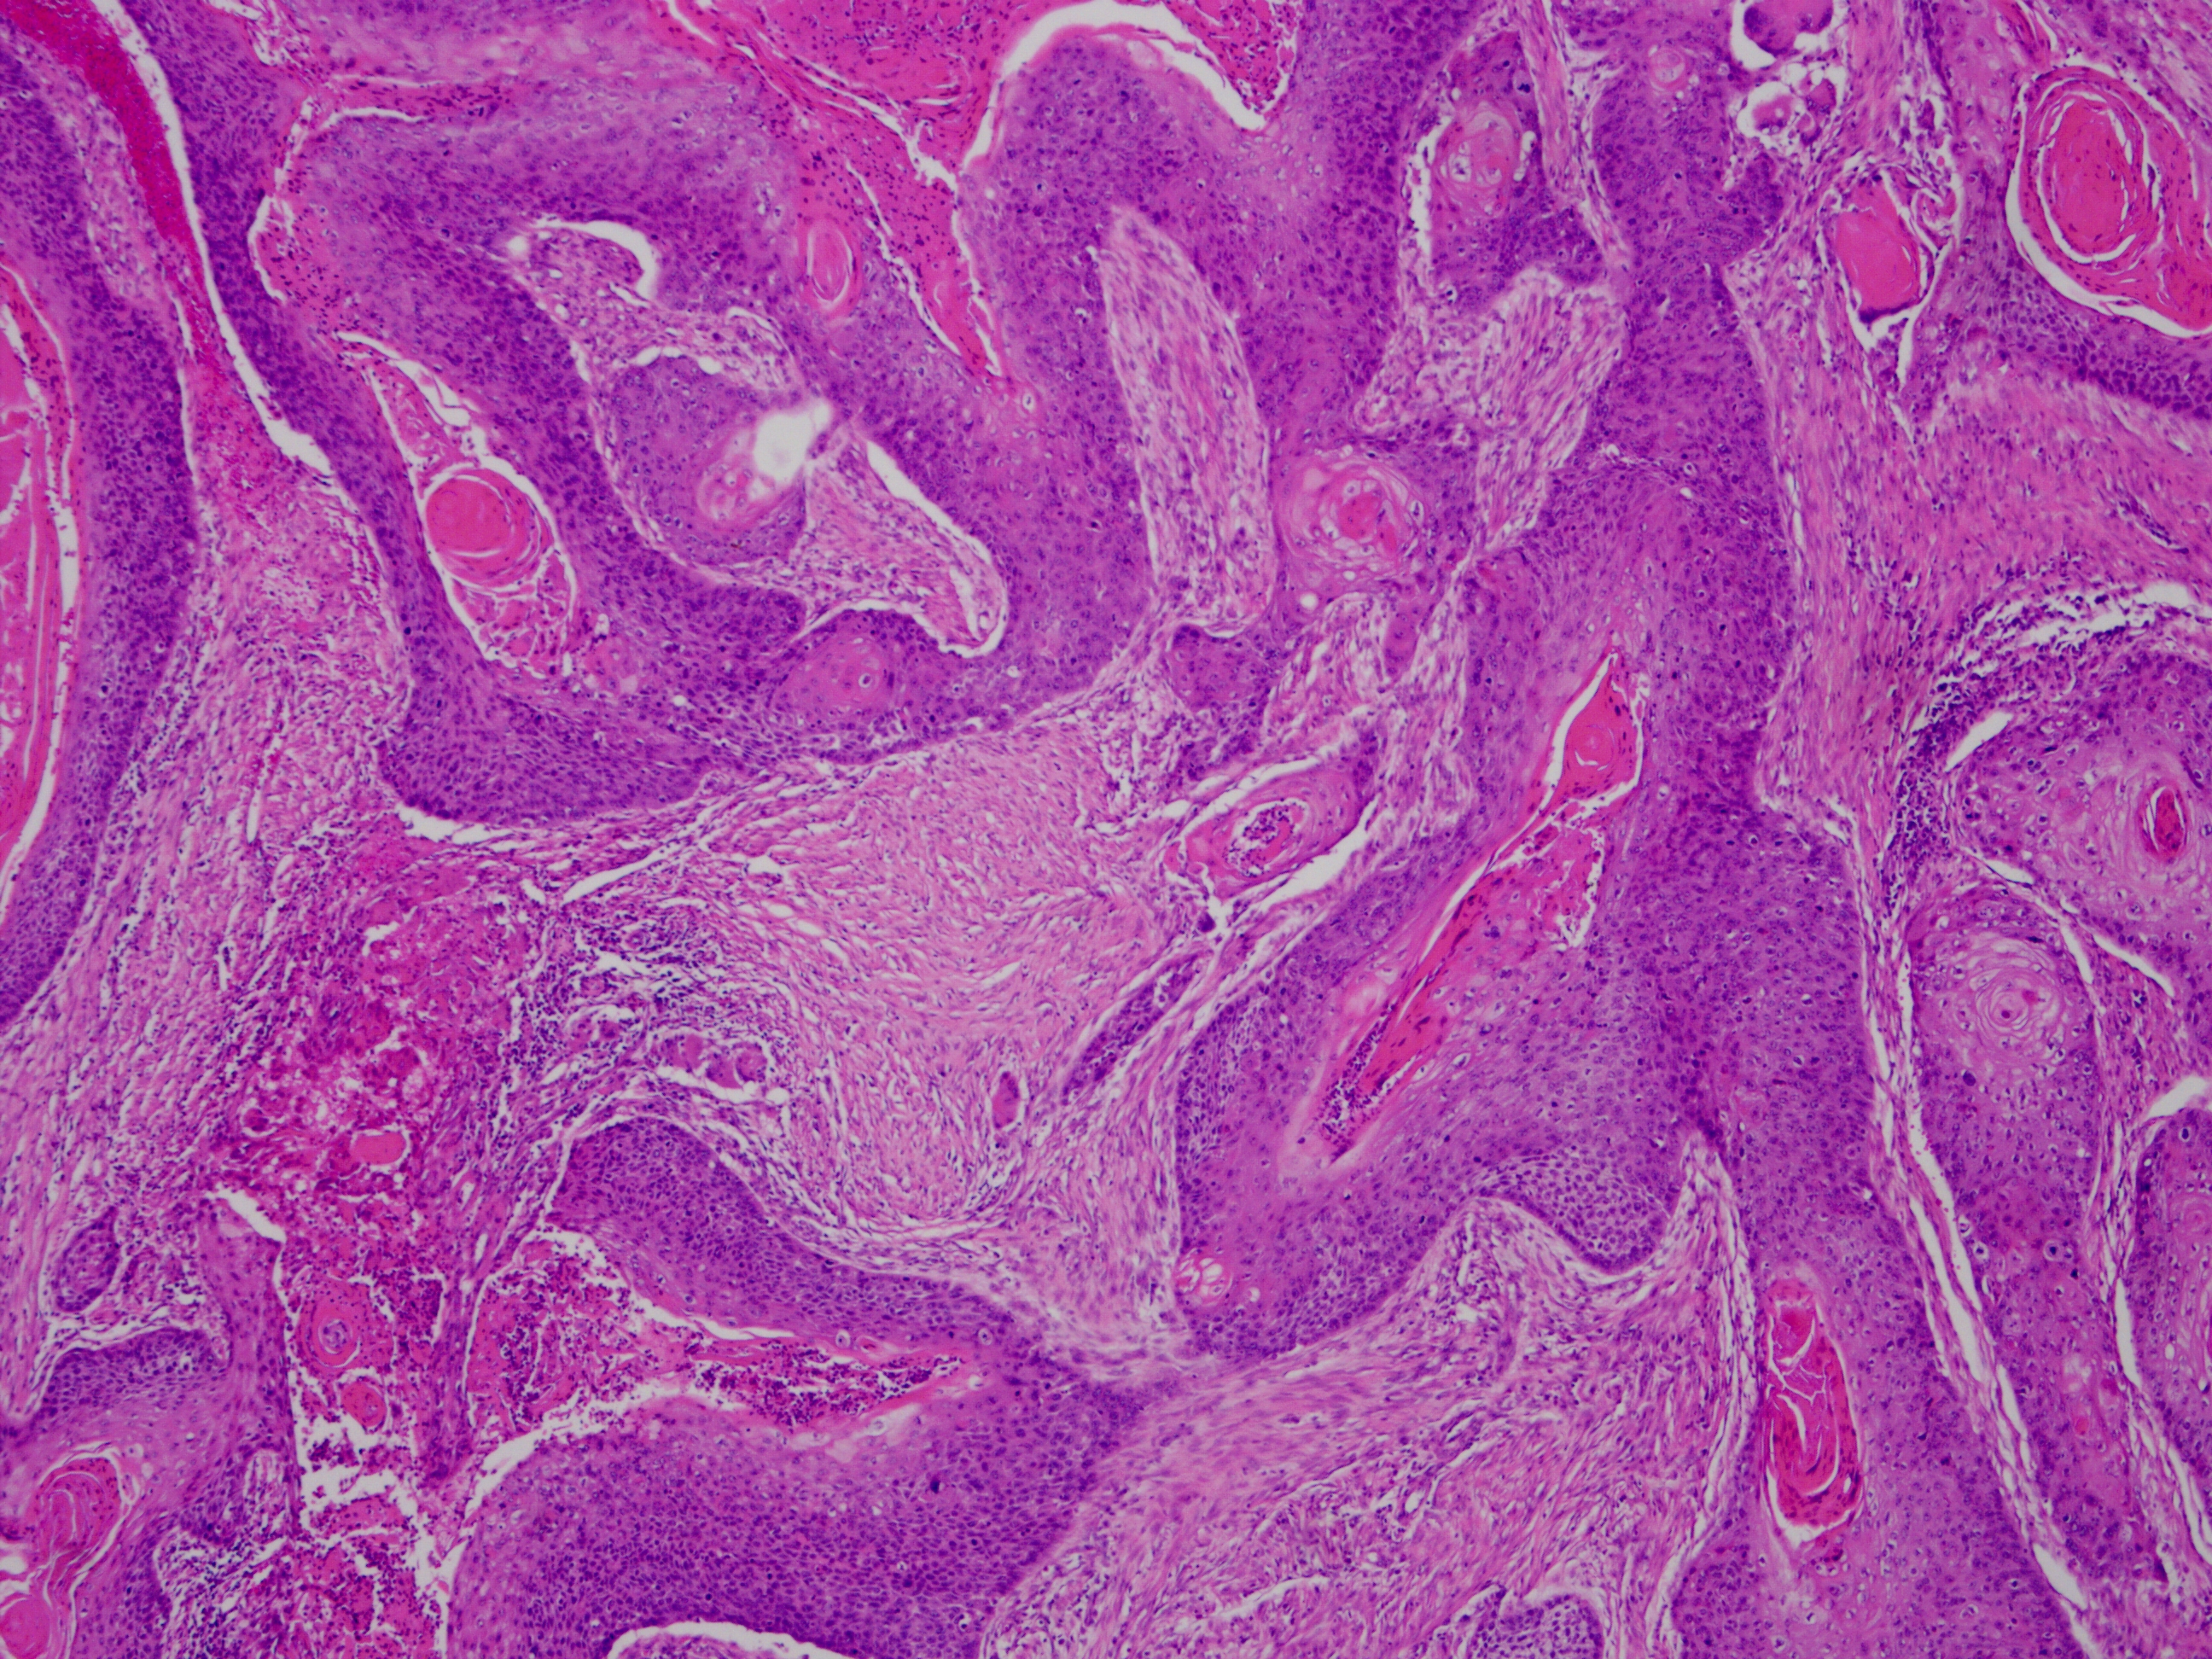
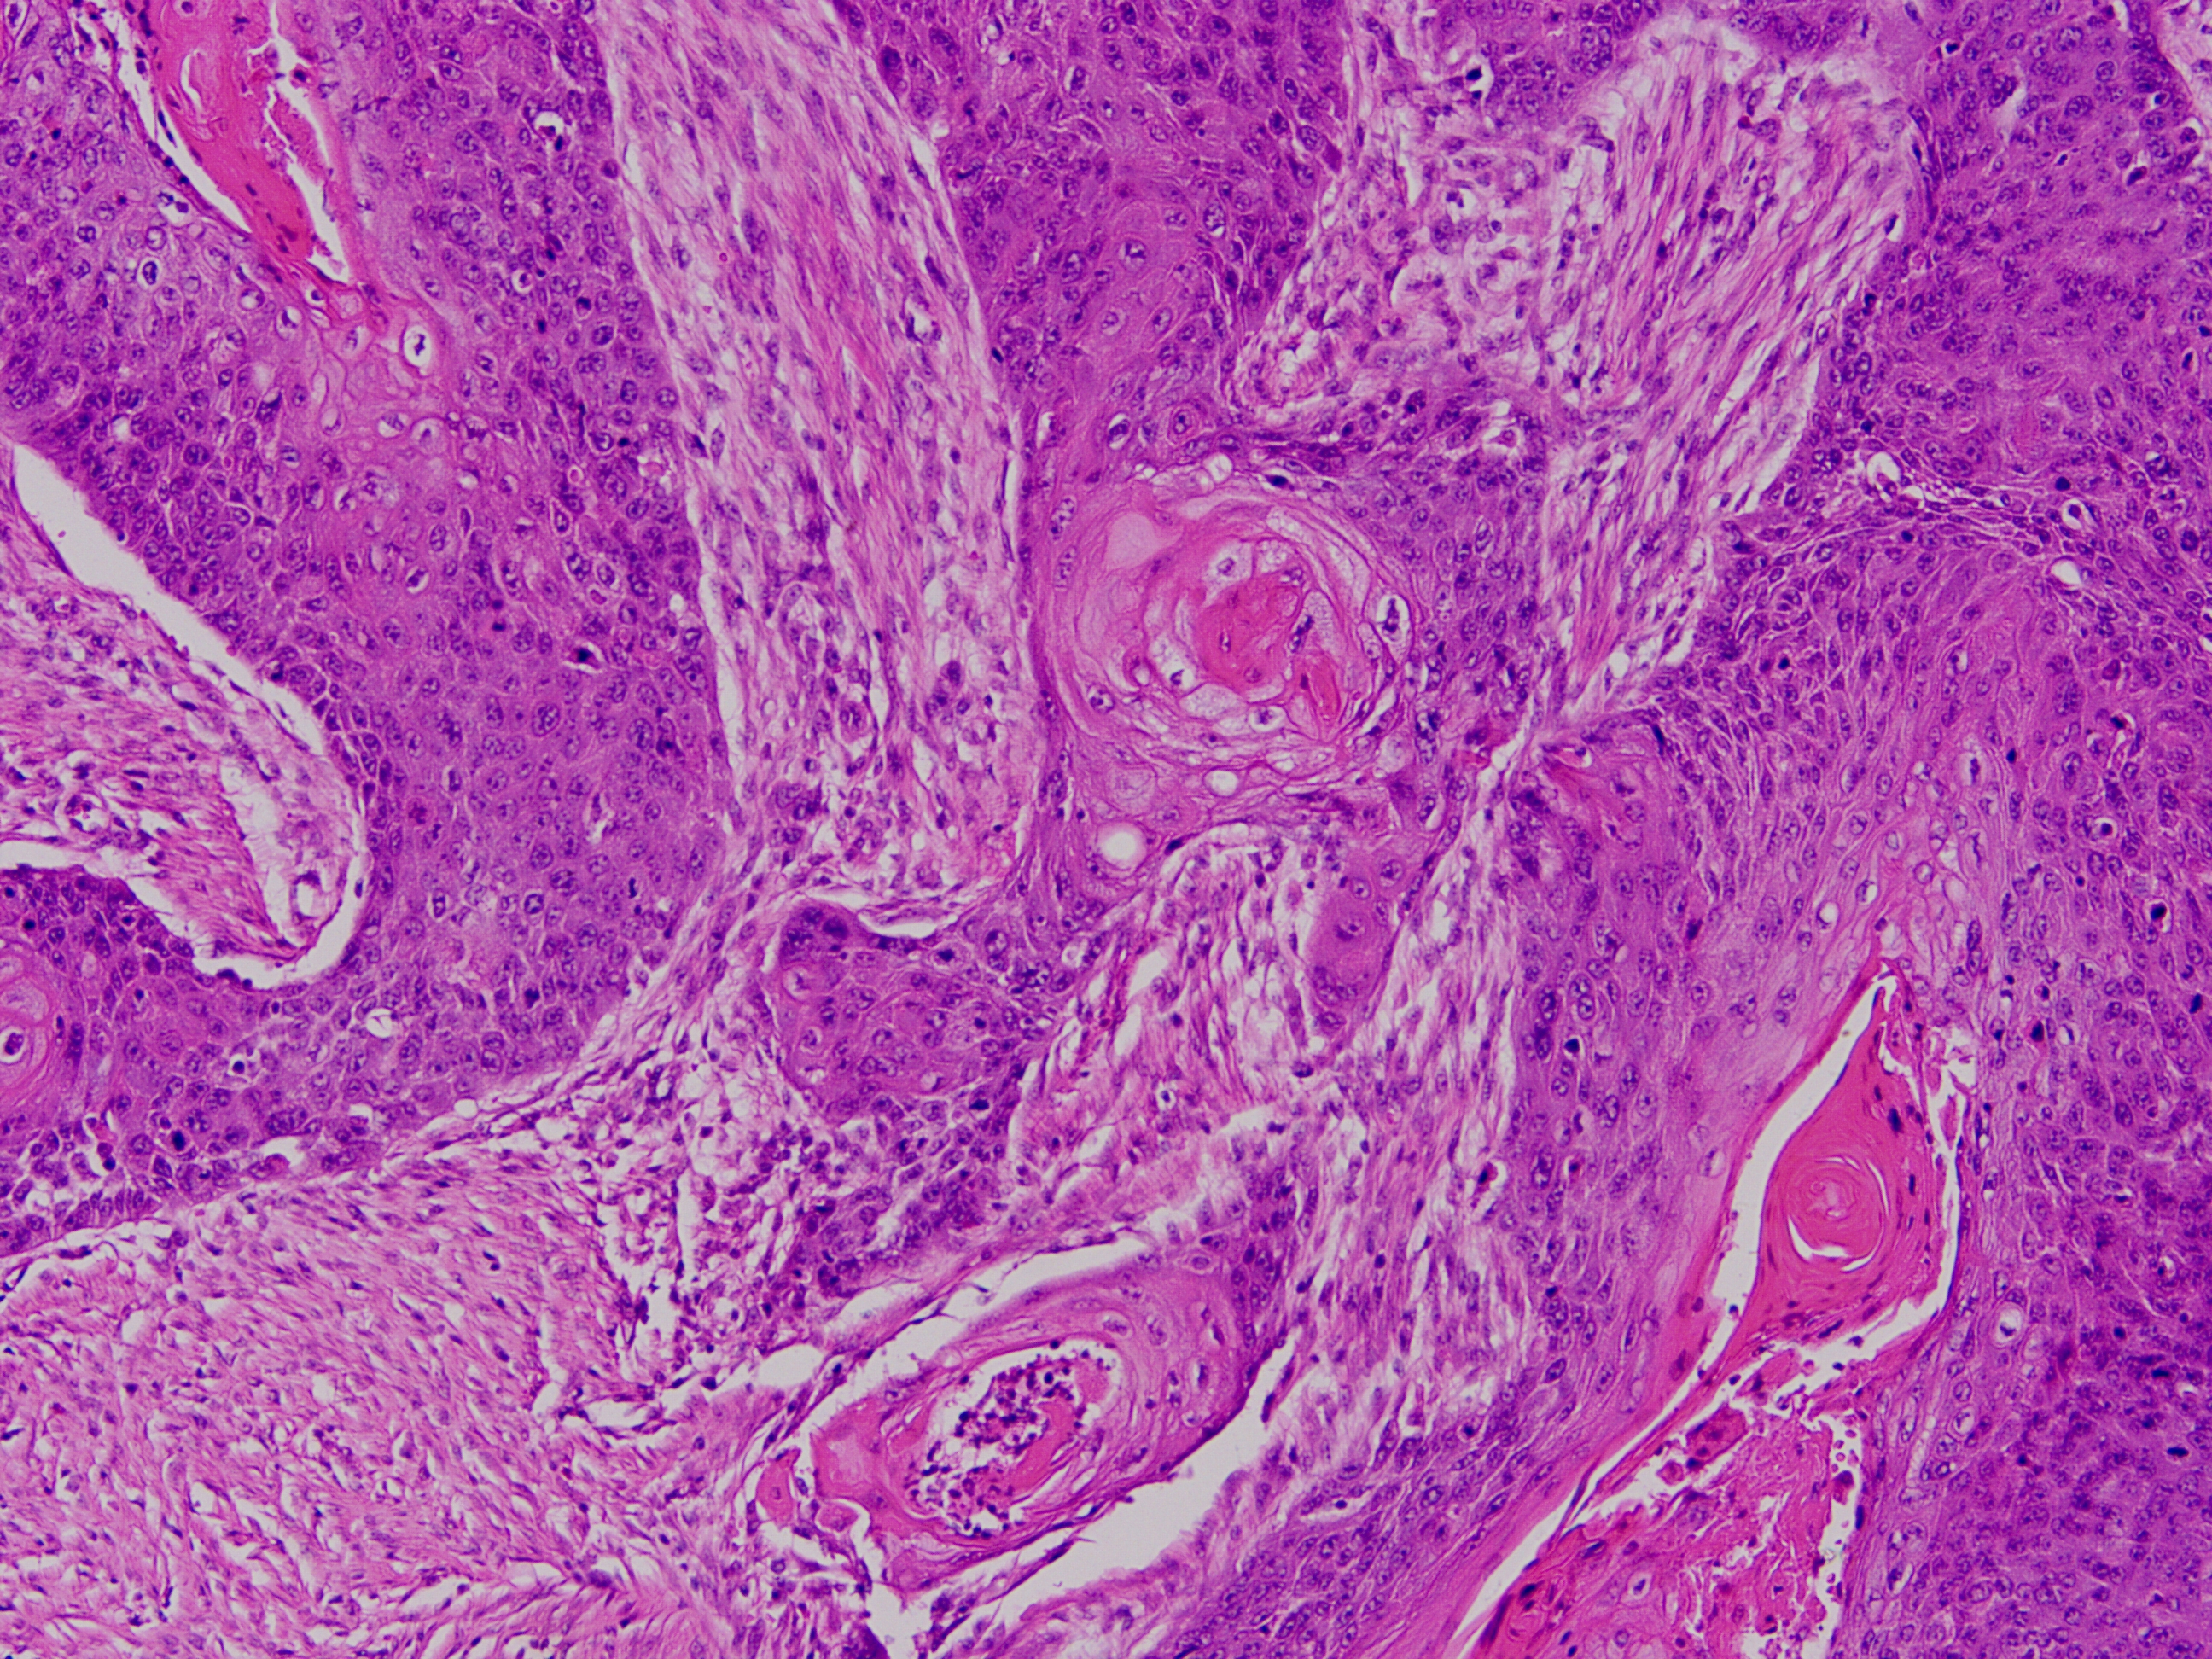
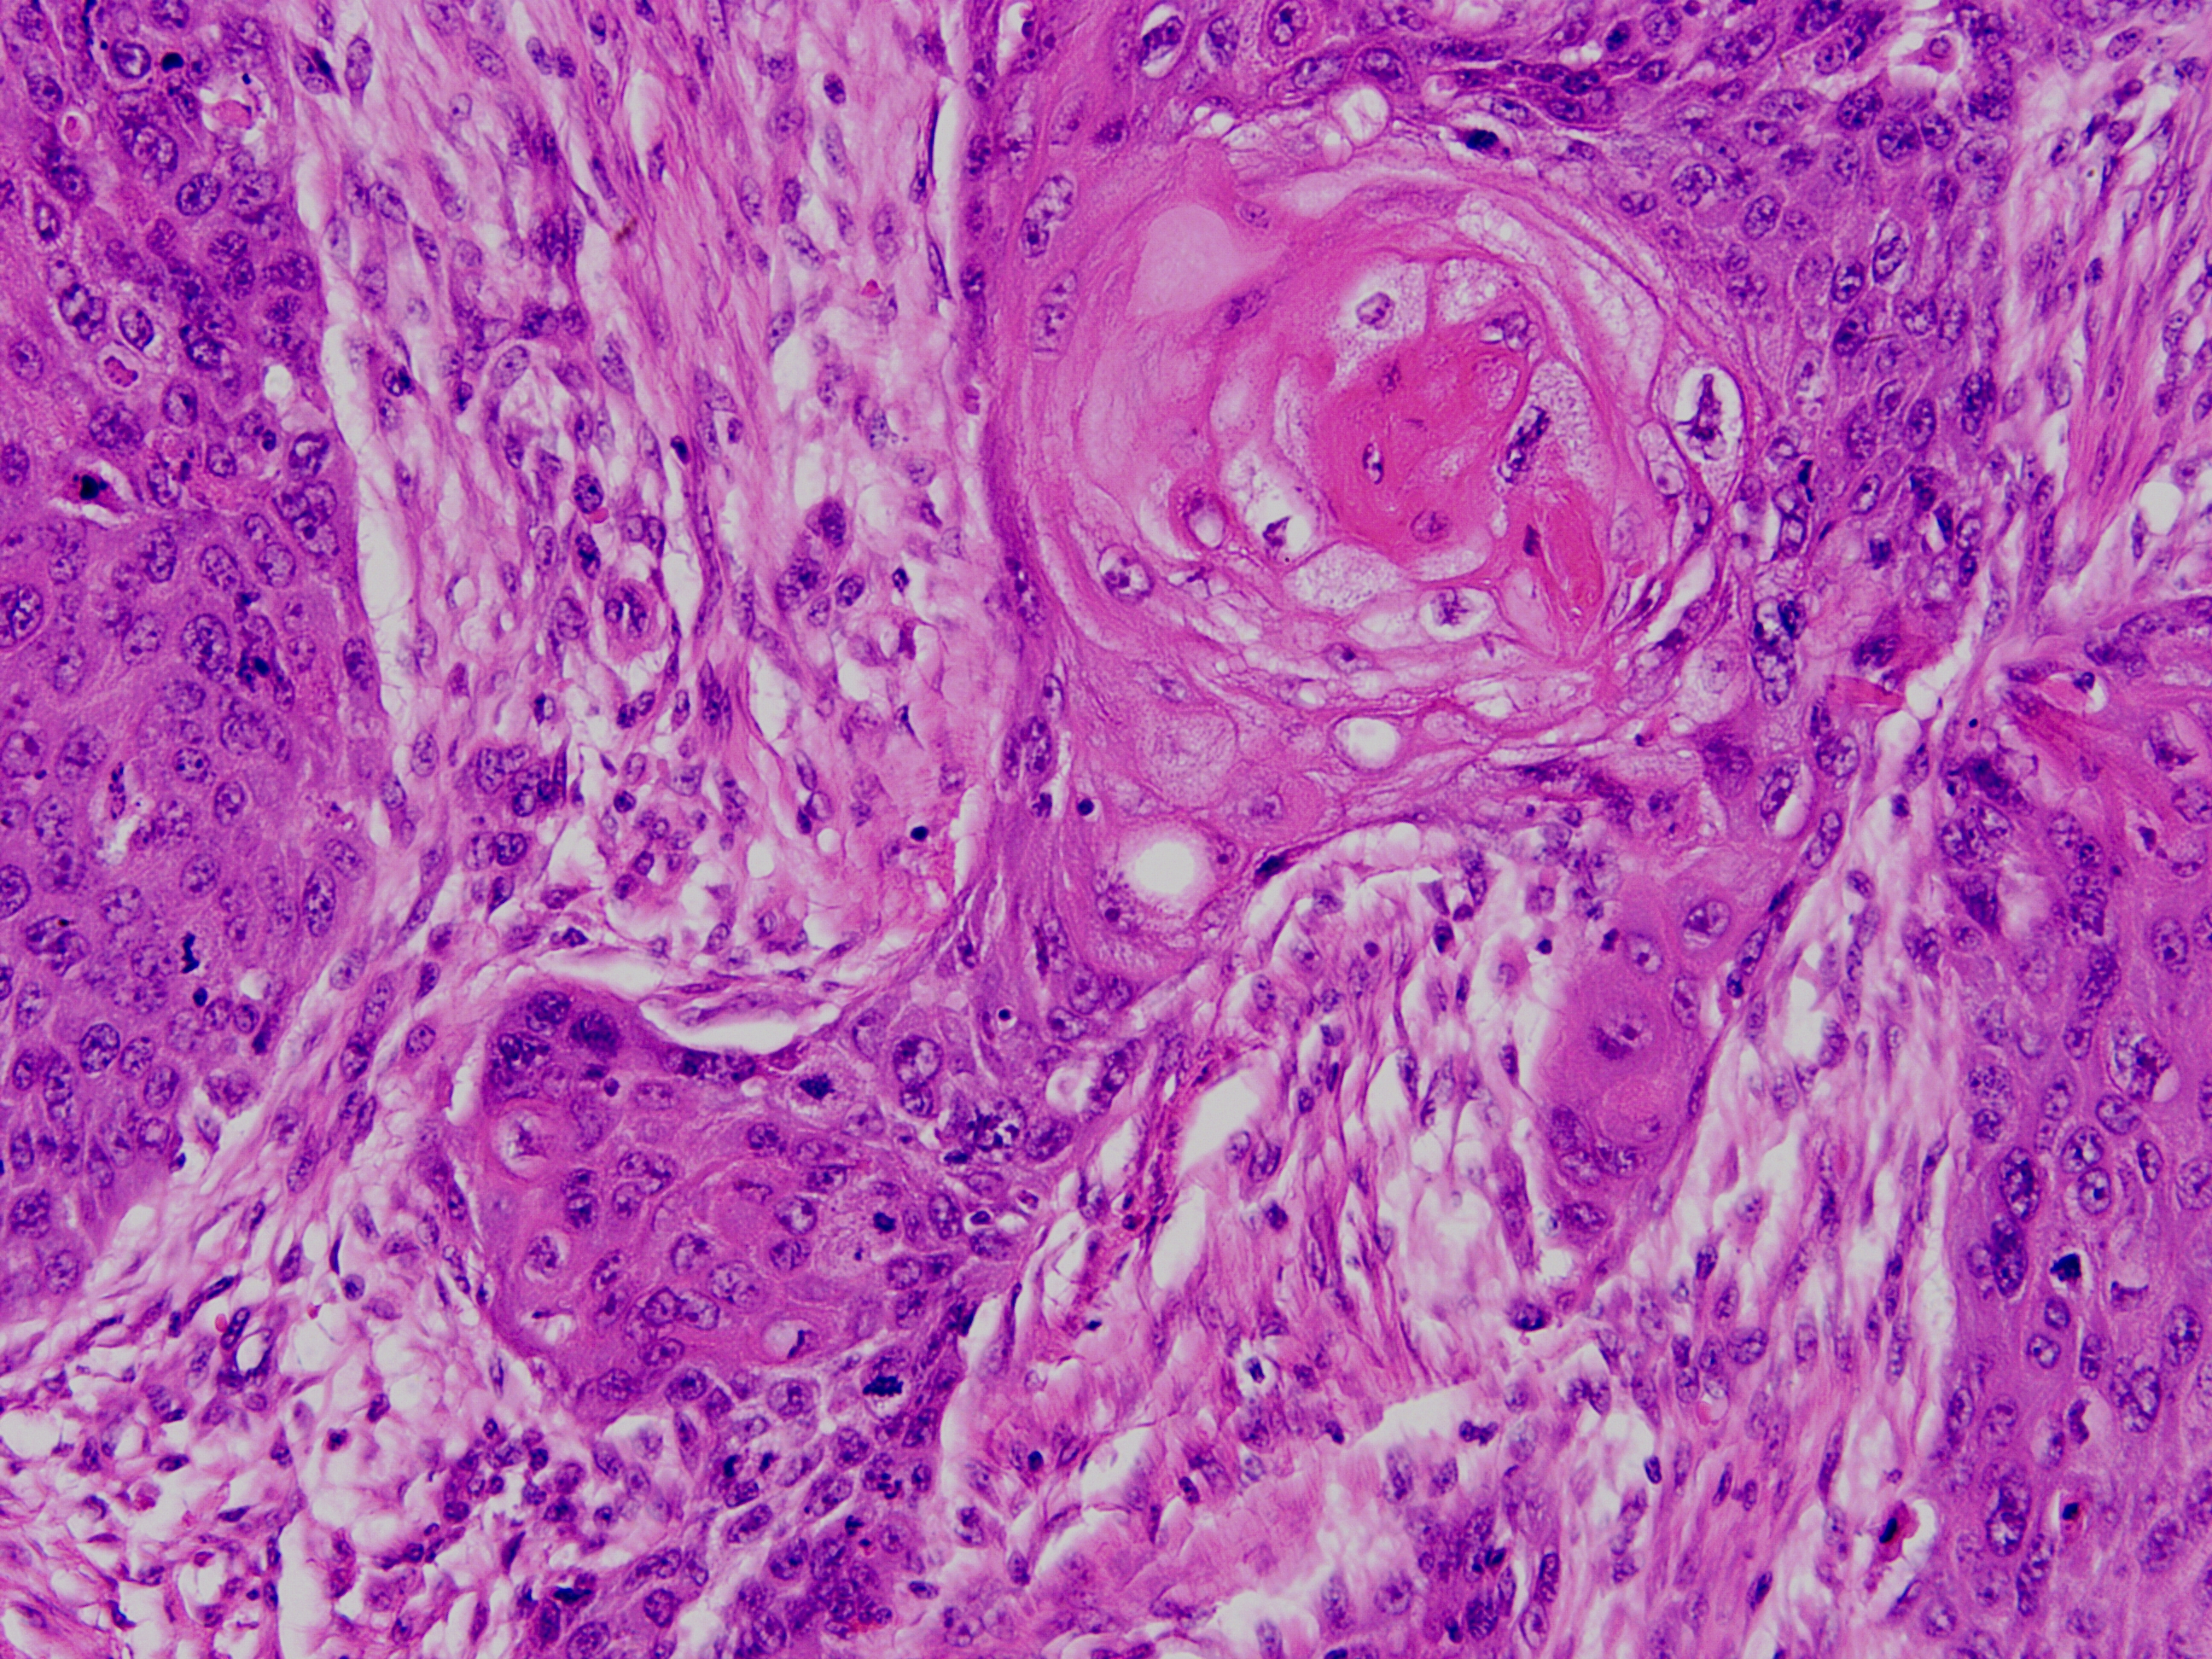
H&E-stained tissue from a patient who had surgery for a lesion of the tongue. The photos show the center of the lesion at ×40, ×100 and ×200, in that order.
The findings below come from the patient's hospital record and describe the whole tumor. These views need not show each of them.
Diagnosis: squamous cell carcinoma
Histologic grade: well differentiated
Intravascular tumor emboli: not noted
Perineural invasion: not noted
Regional lymph node metastasis: noted
Surgical margin: negative